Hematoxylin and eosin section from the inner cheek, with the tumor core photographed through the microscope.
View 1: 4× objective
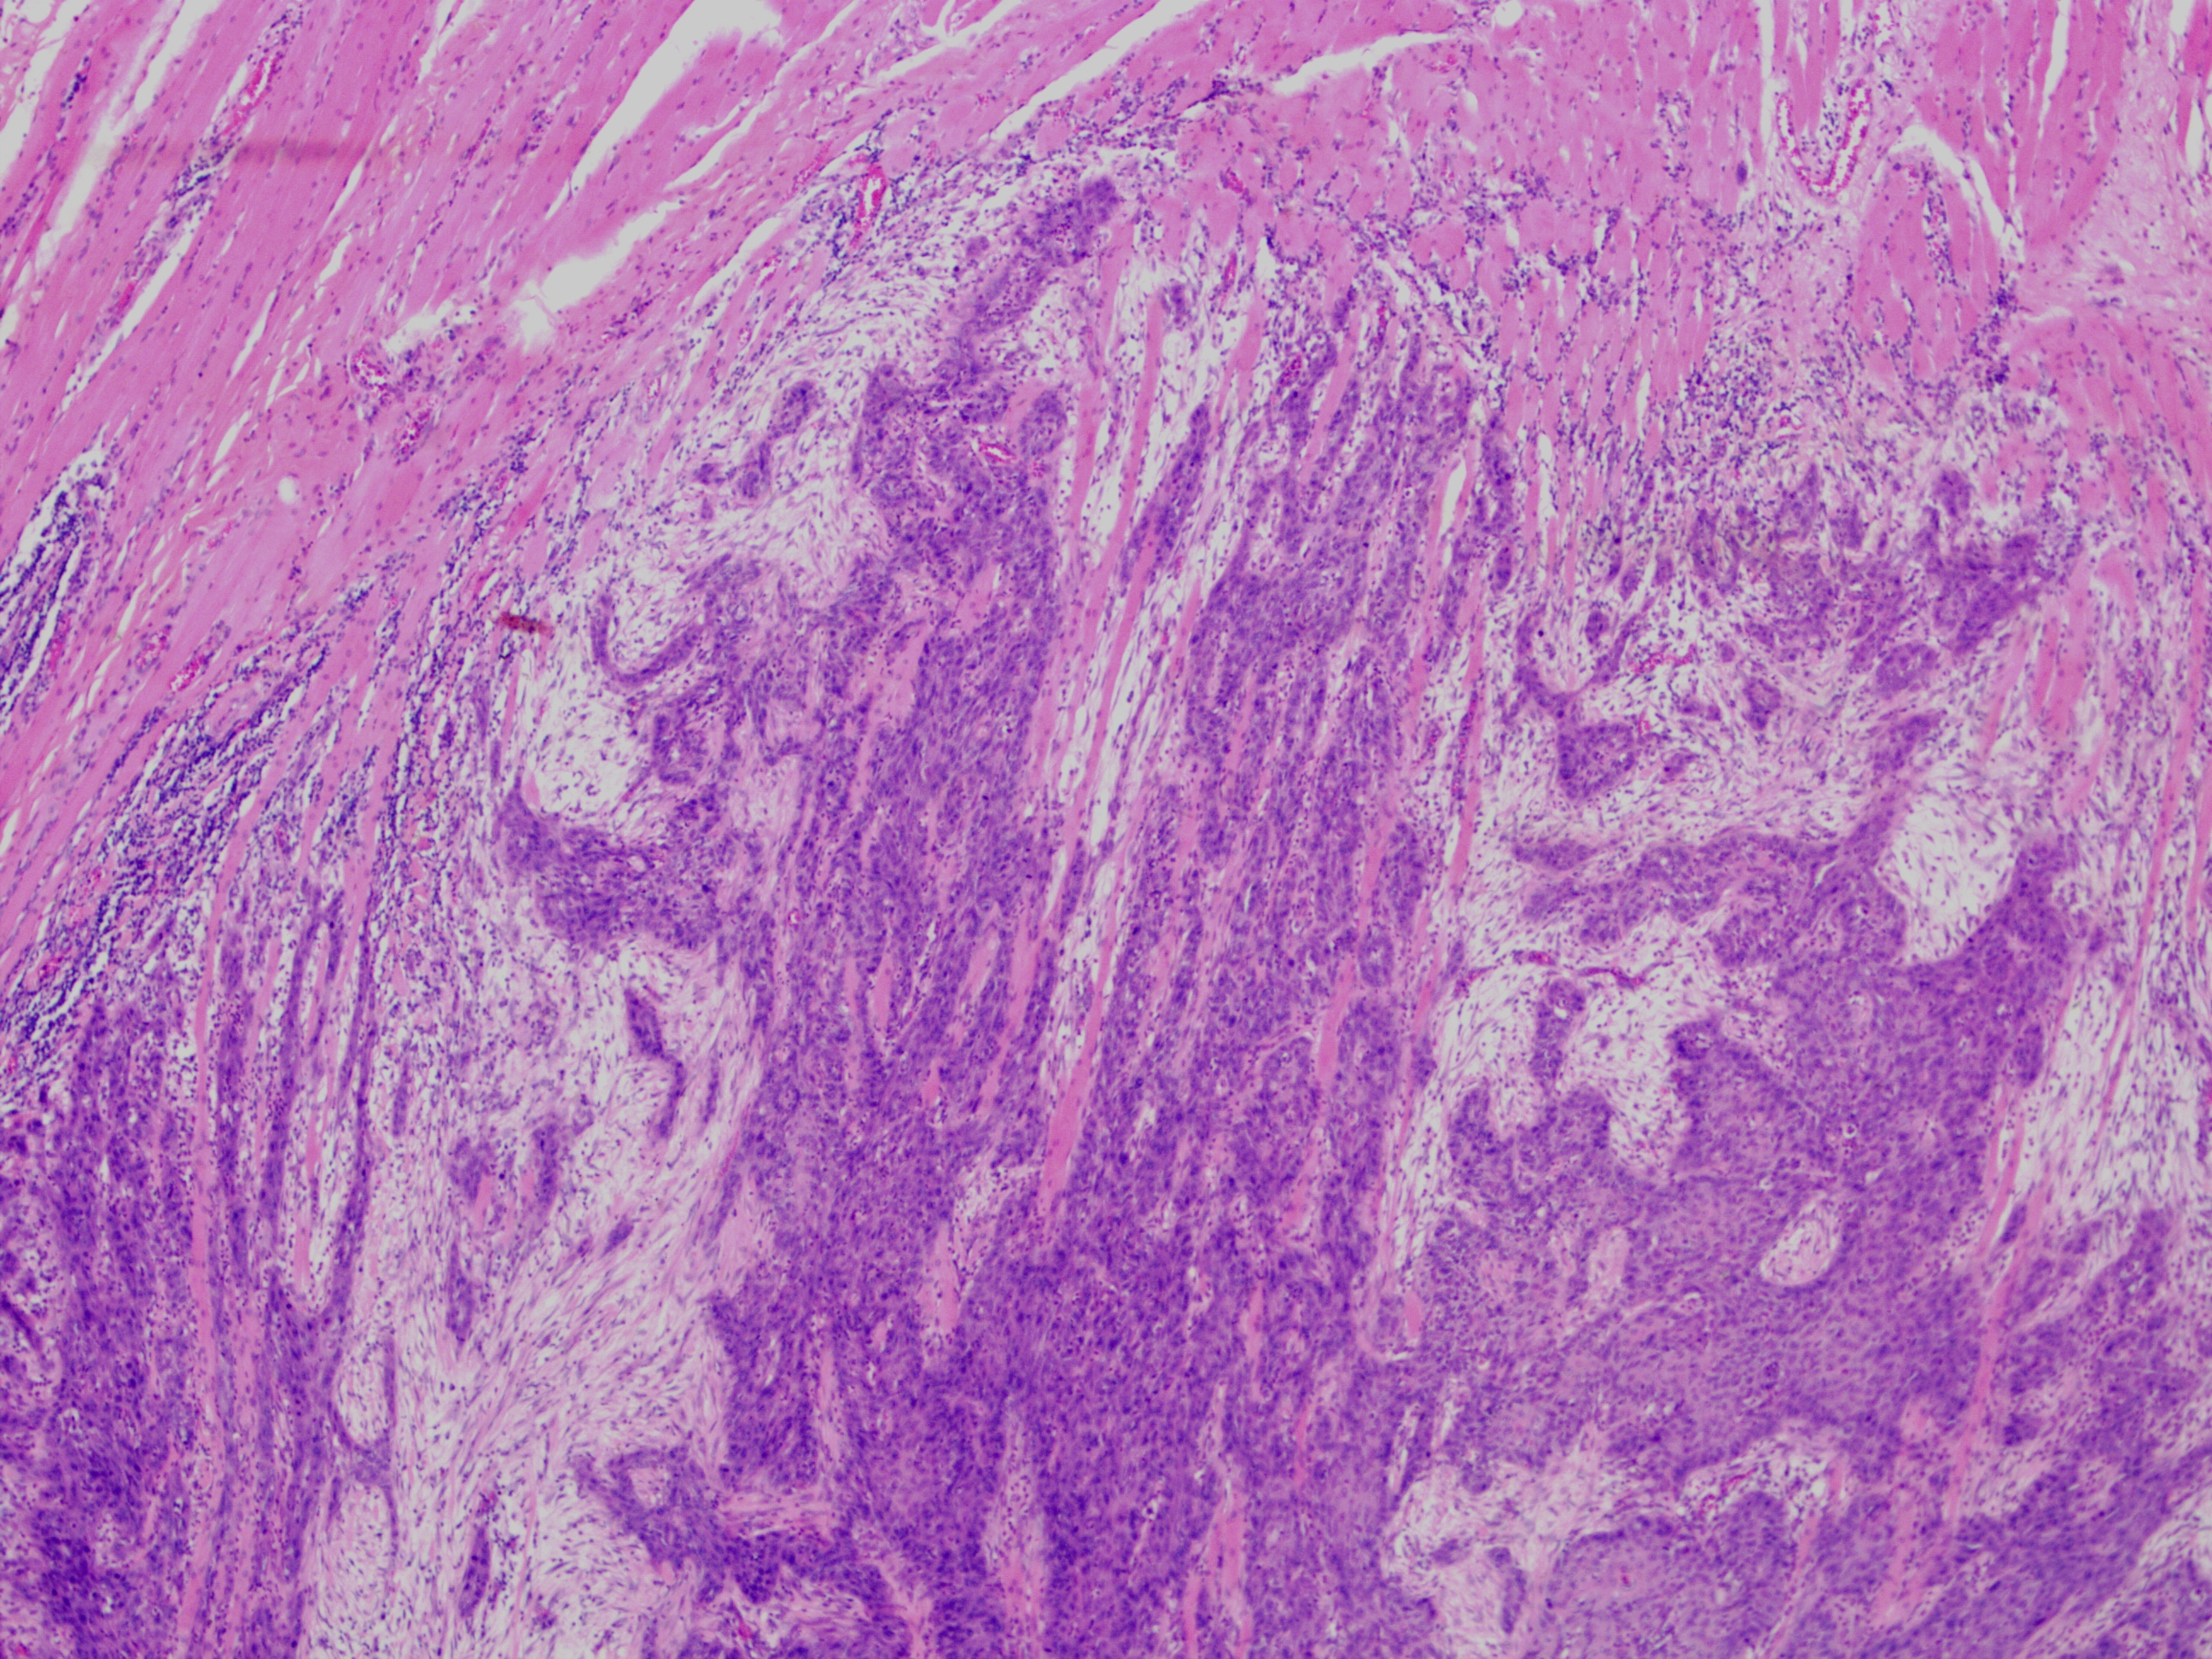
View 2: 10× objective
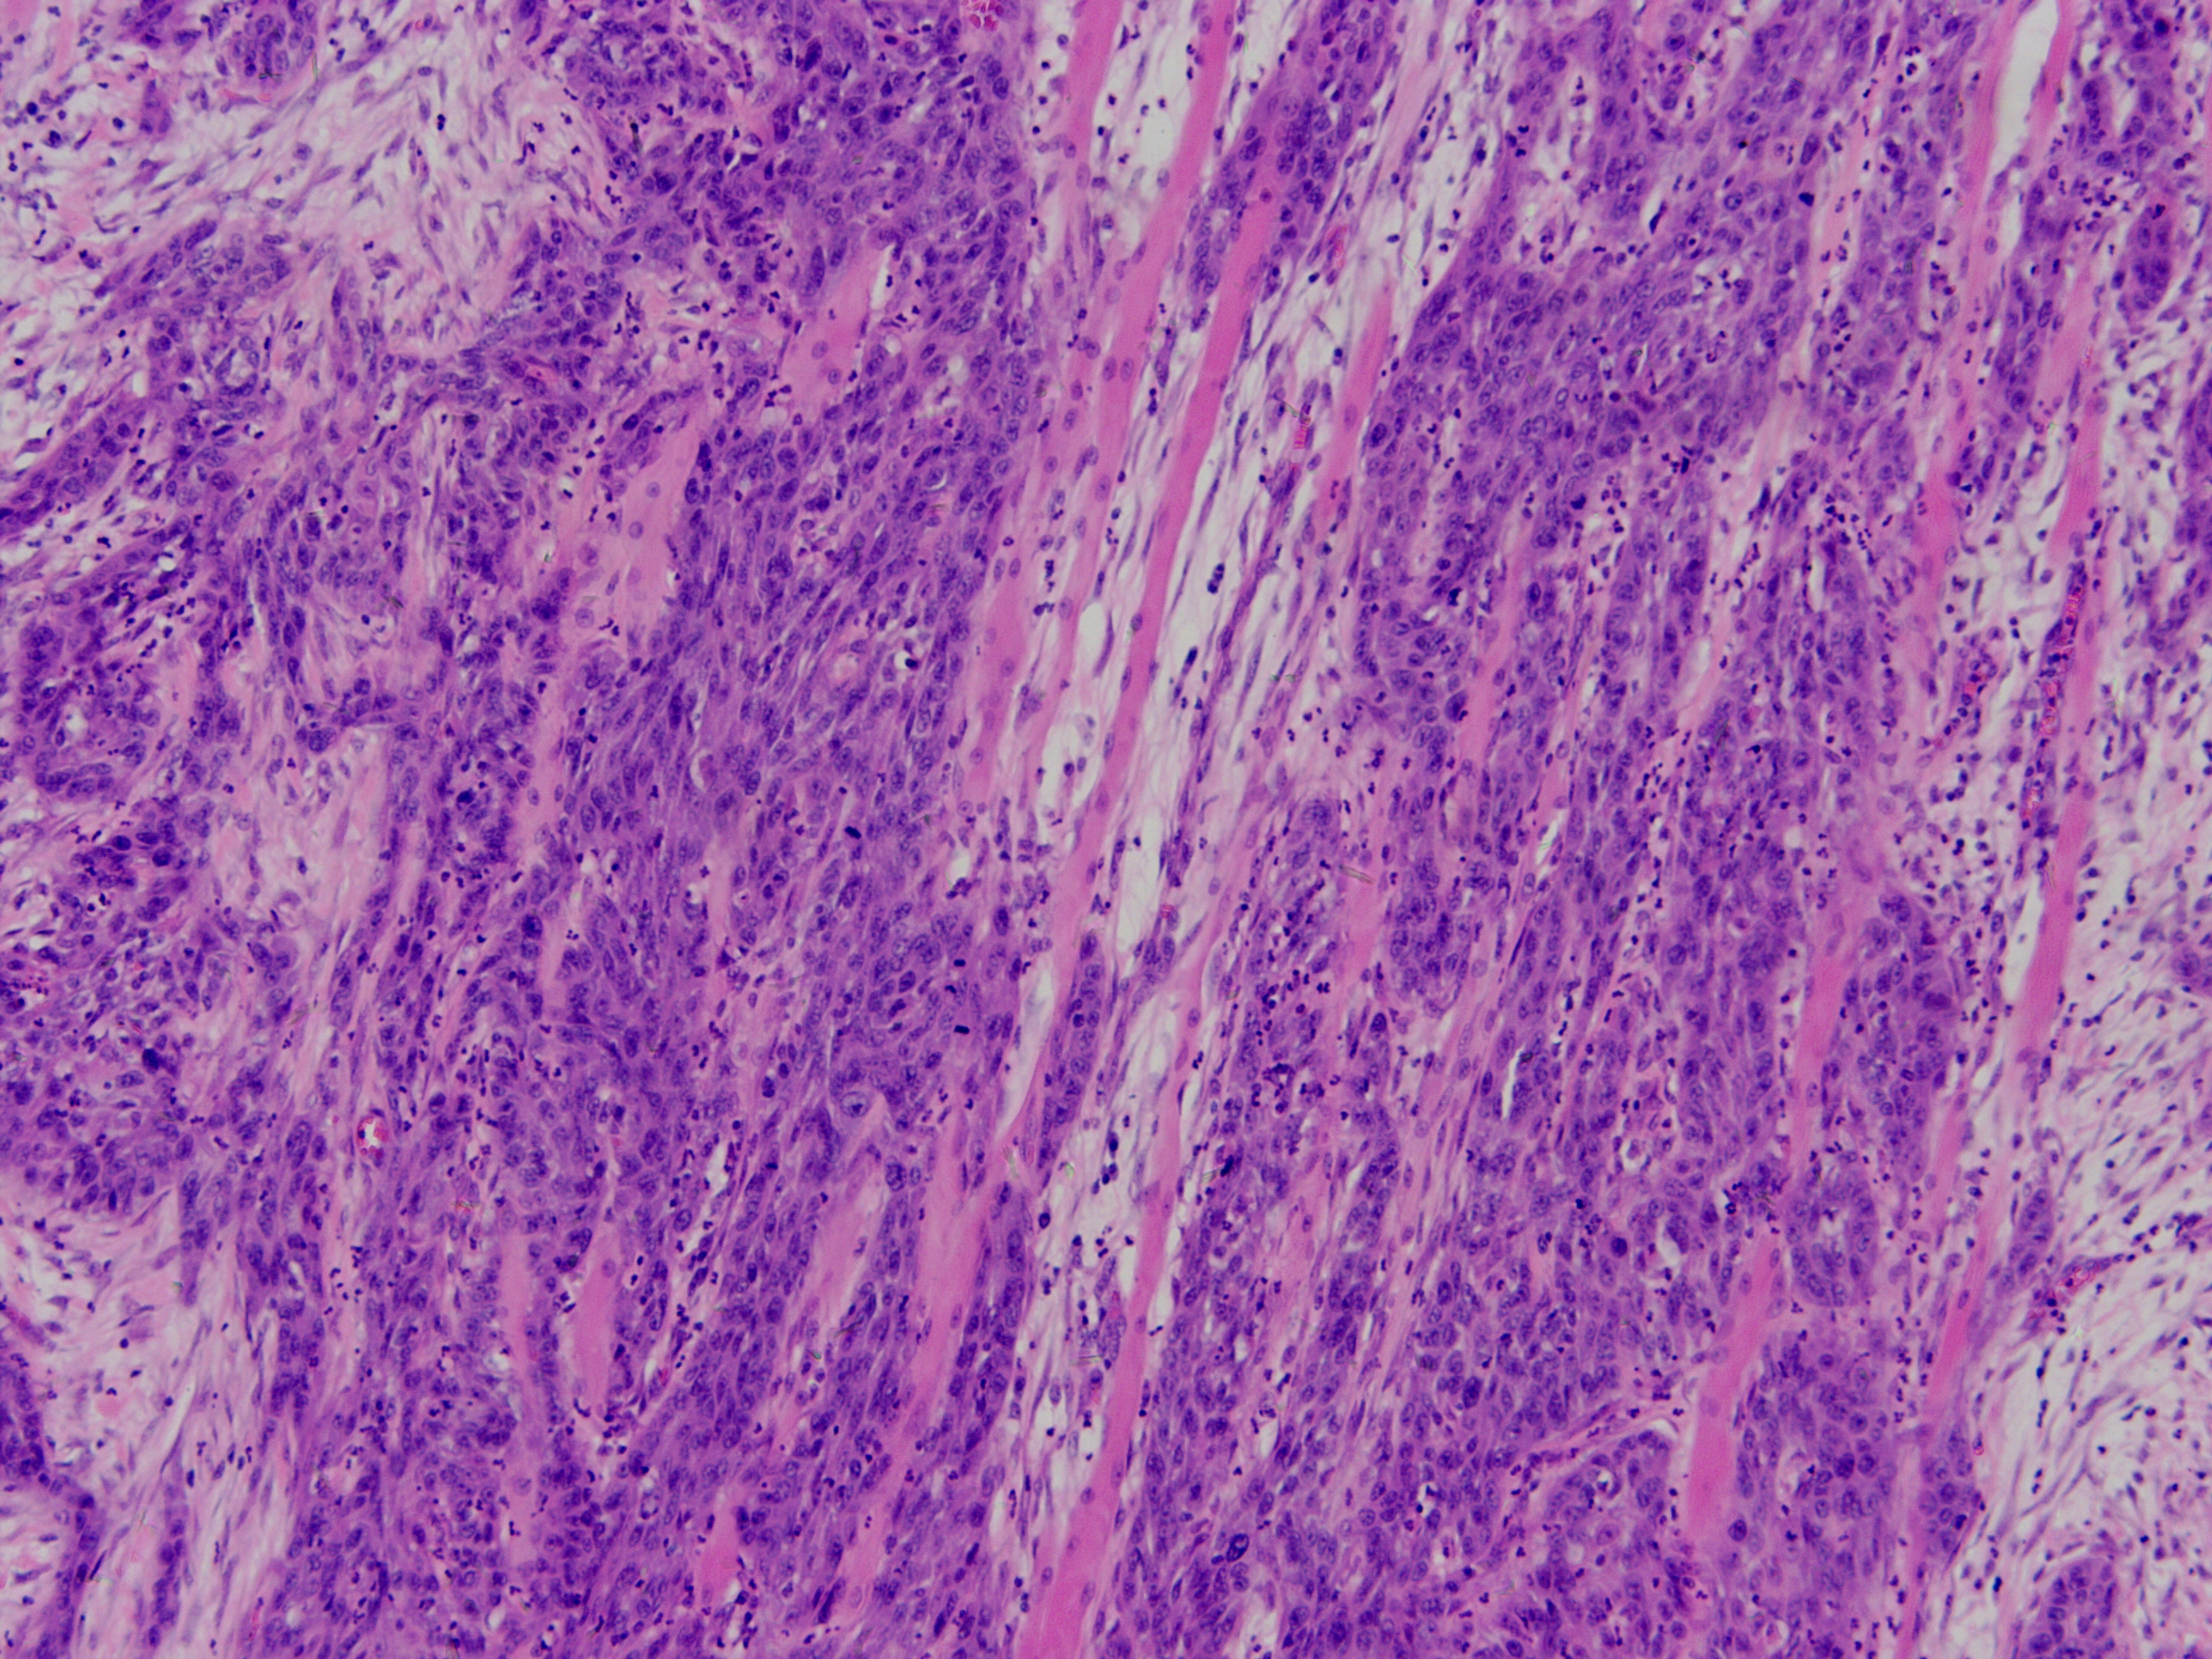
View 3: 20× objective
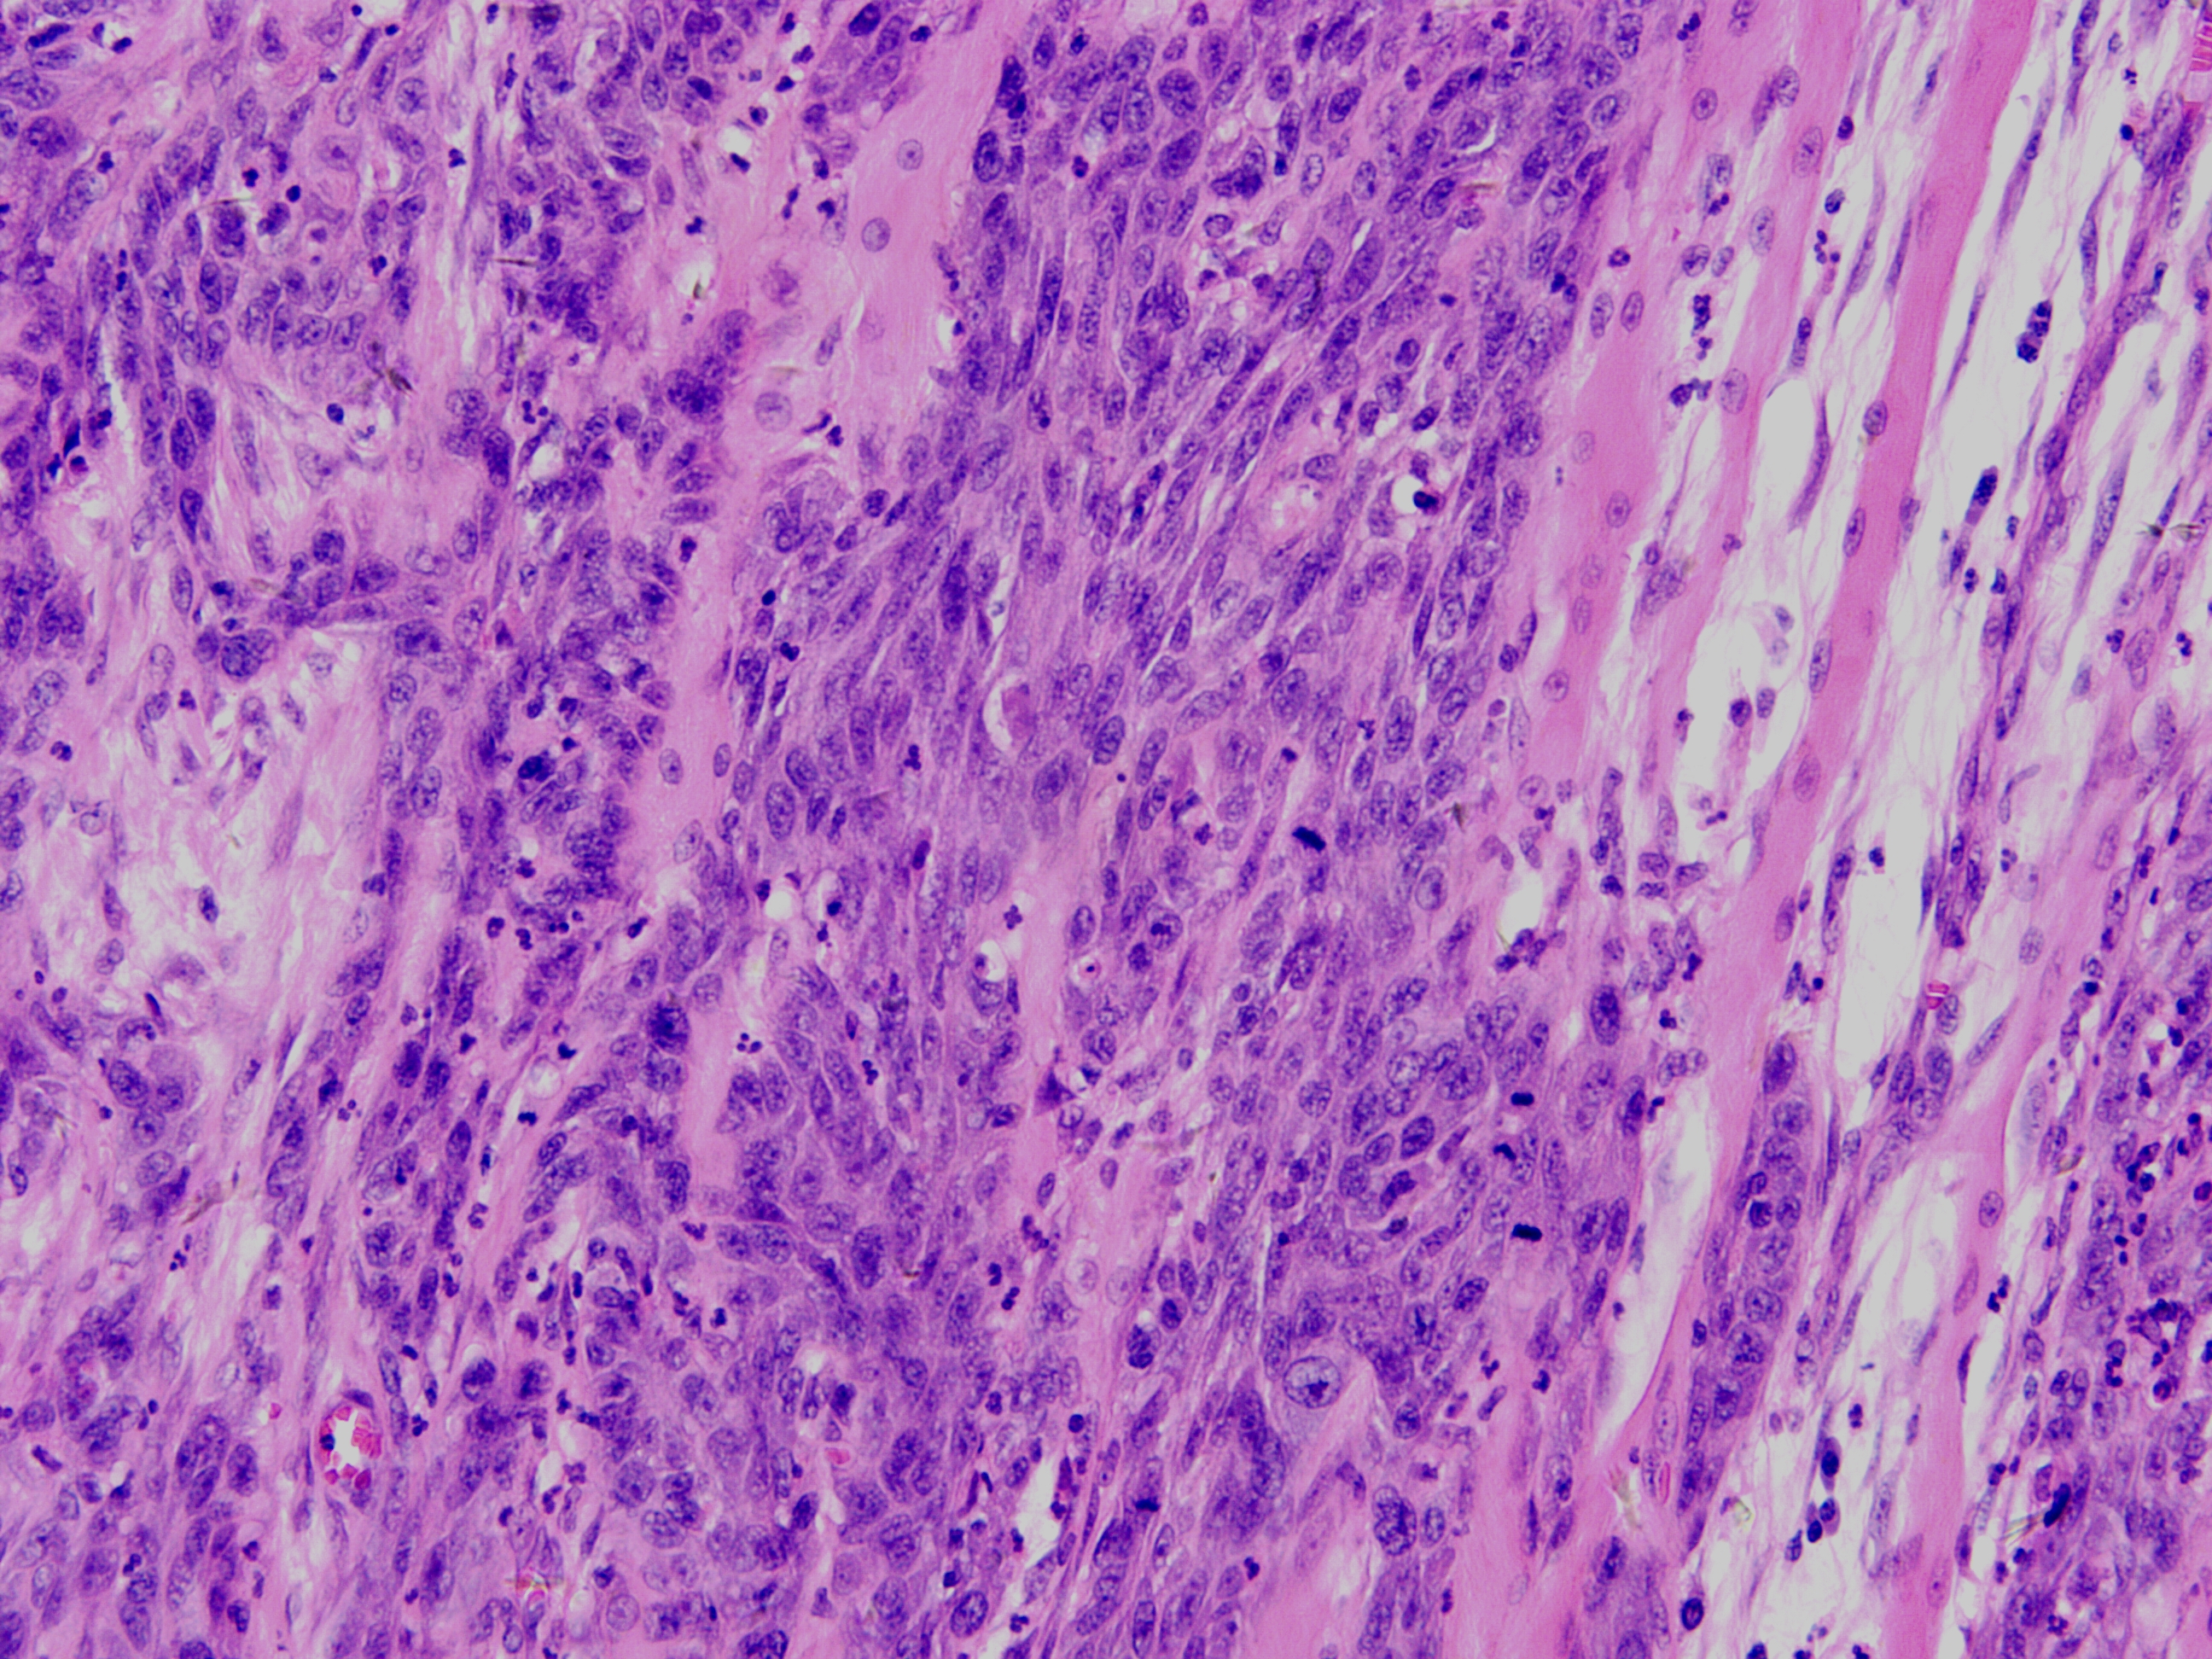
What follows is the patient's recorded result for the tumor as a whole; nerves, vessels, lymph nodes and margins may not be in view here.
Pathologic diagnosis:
Poorly differentiated oral squamous cell carcinoma.
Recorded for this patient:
The patient's record lists metastasis to head and neck lymph nodes. No evidence of intravascular tumor emboli or perineural invasion (PNI) is recorded. The record gives the resection margin as clear of tumor.